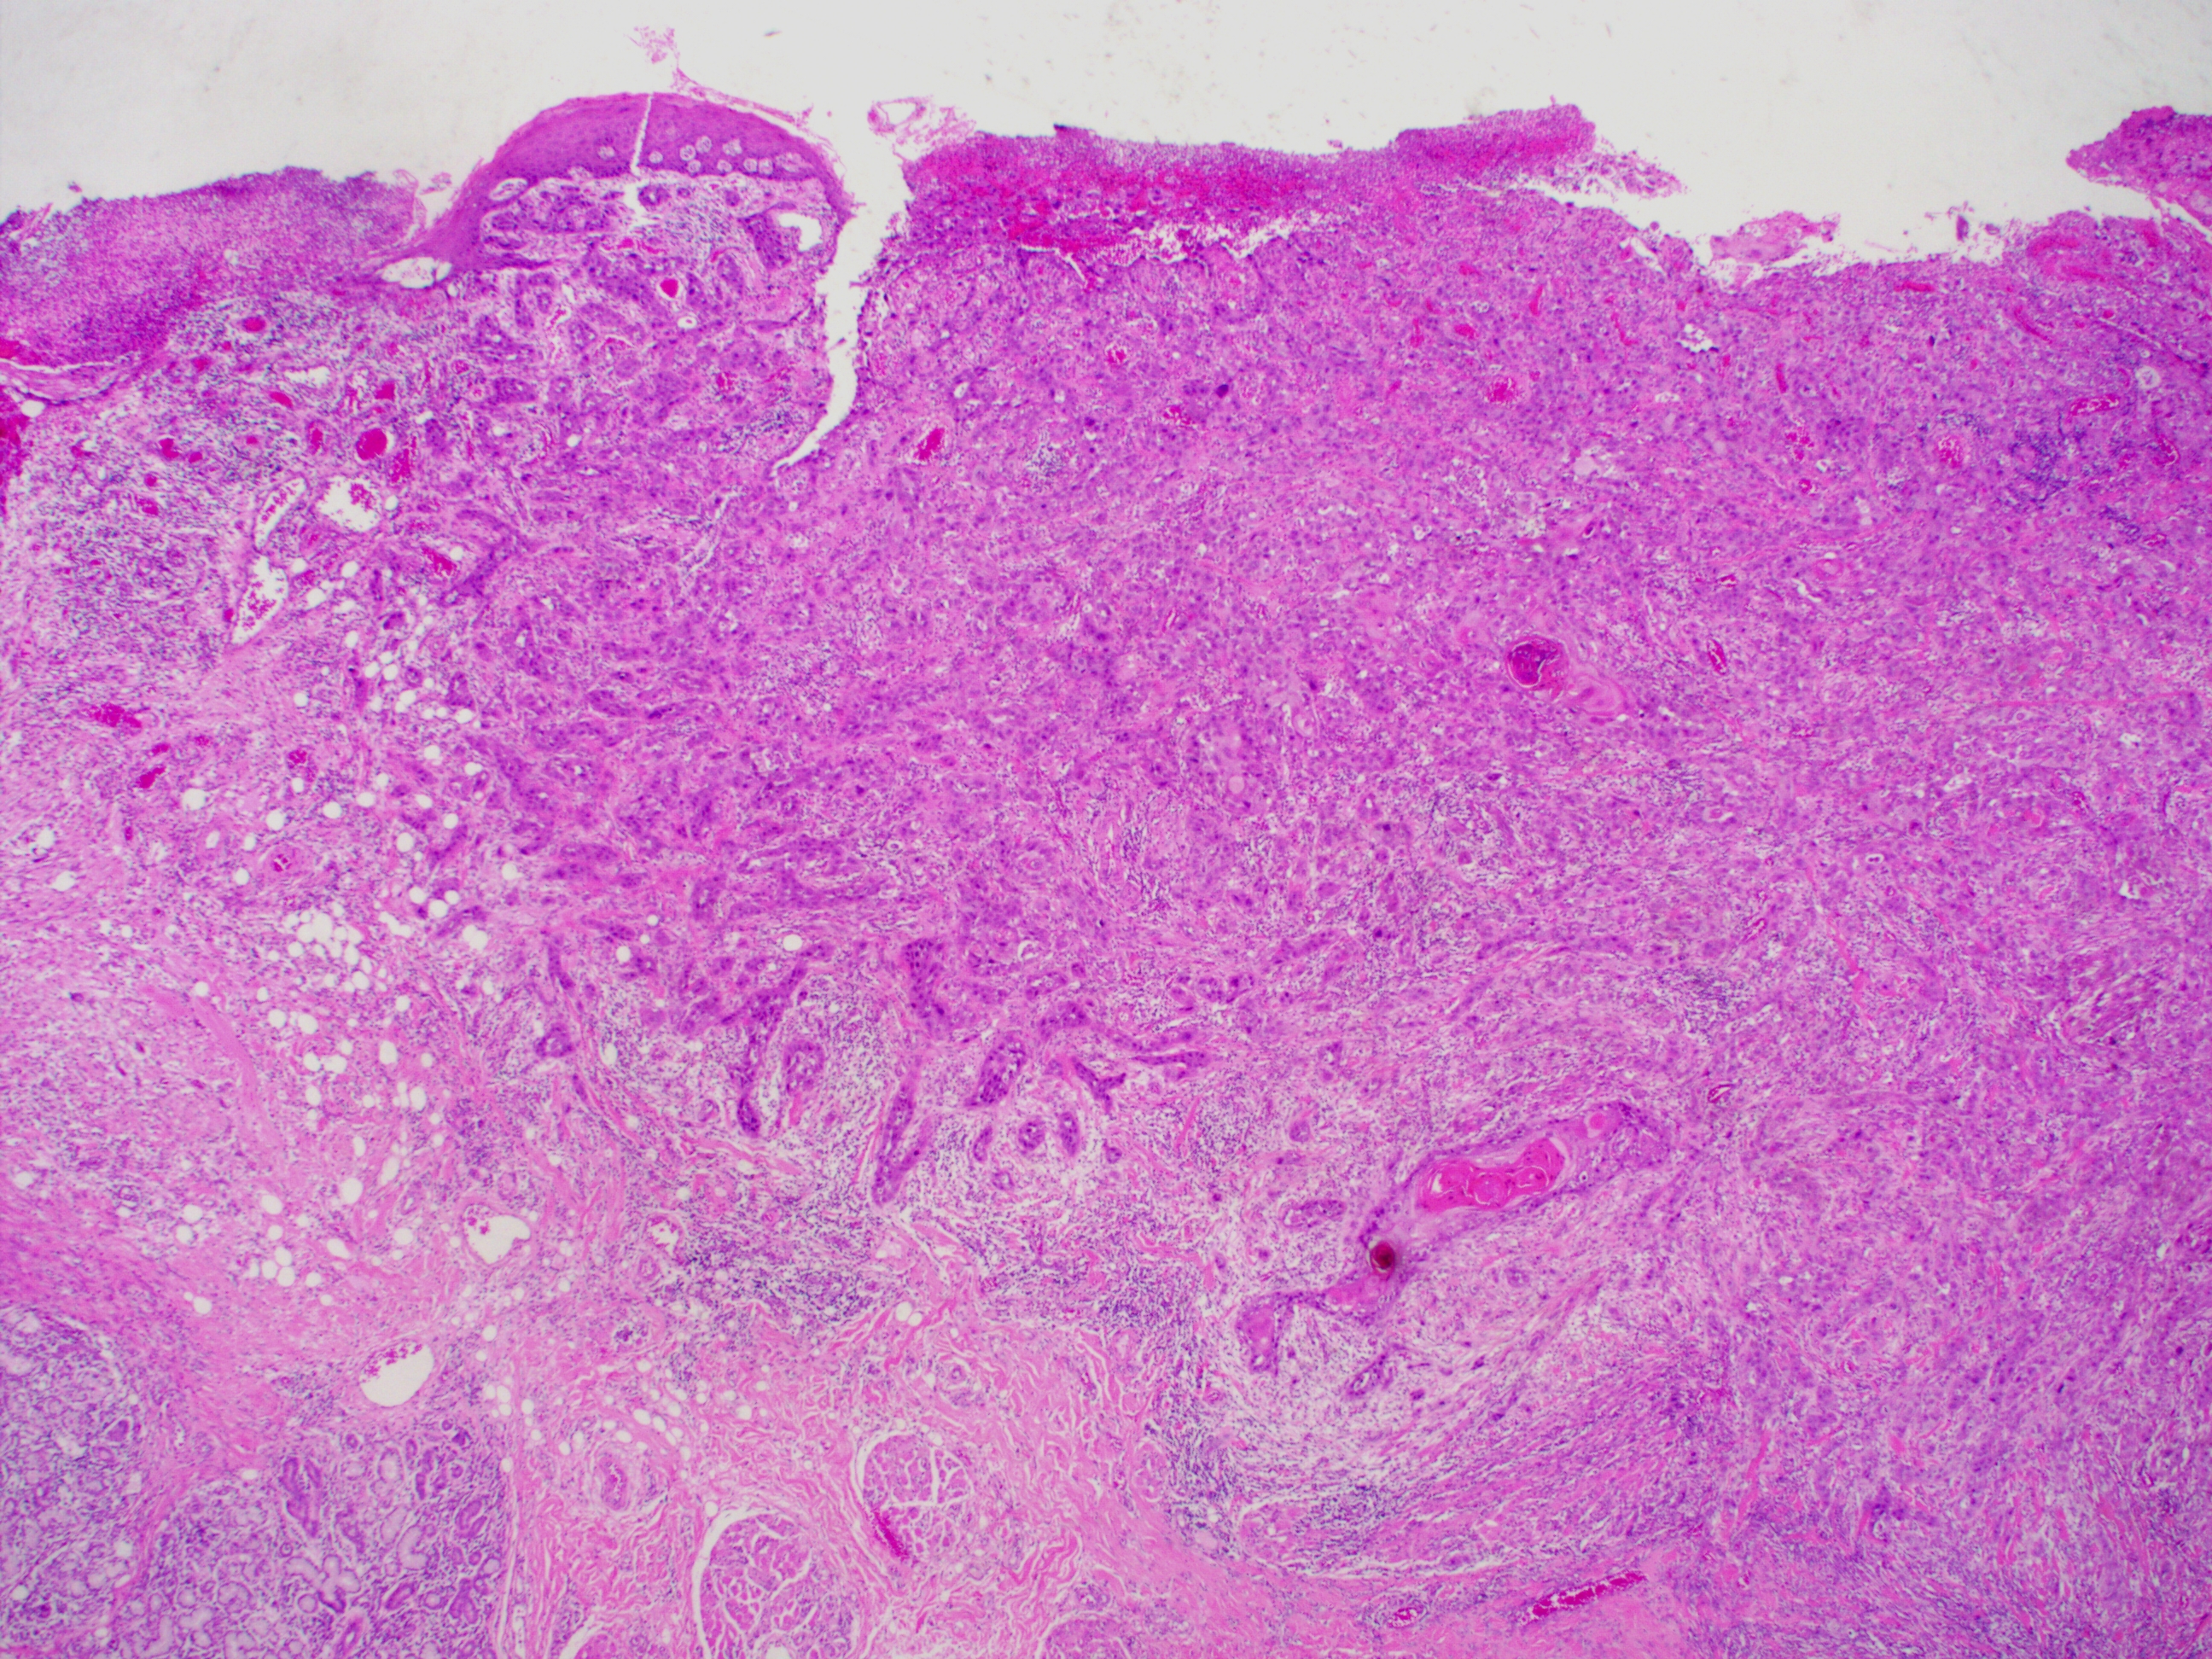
View 1: original magnification ×20.
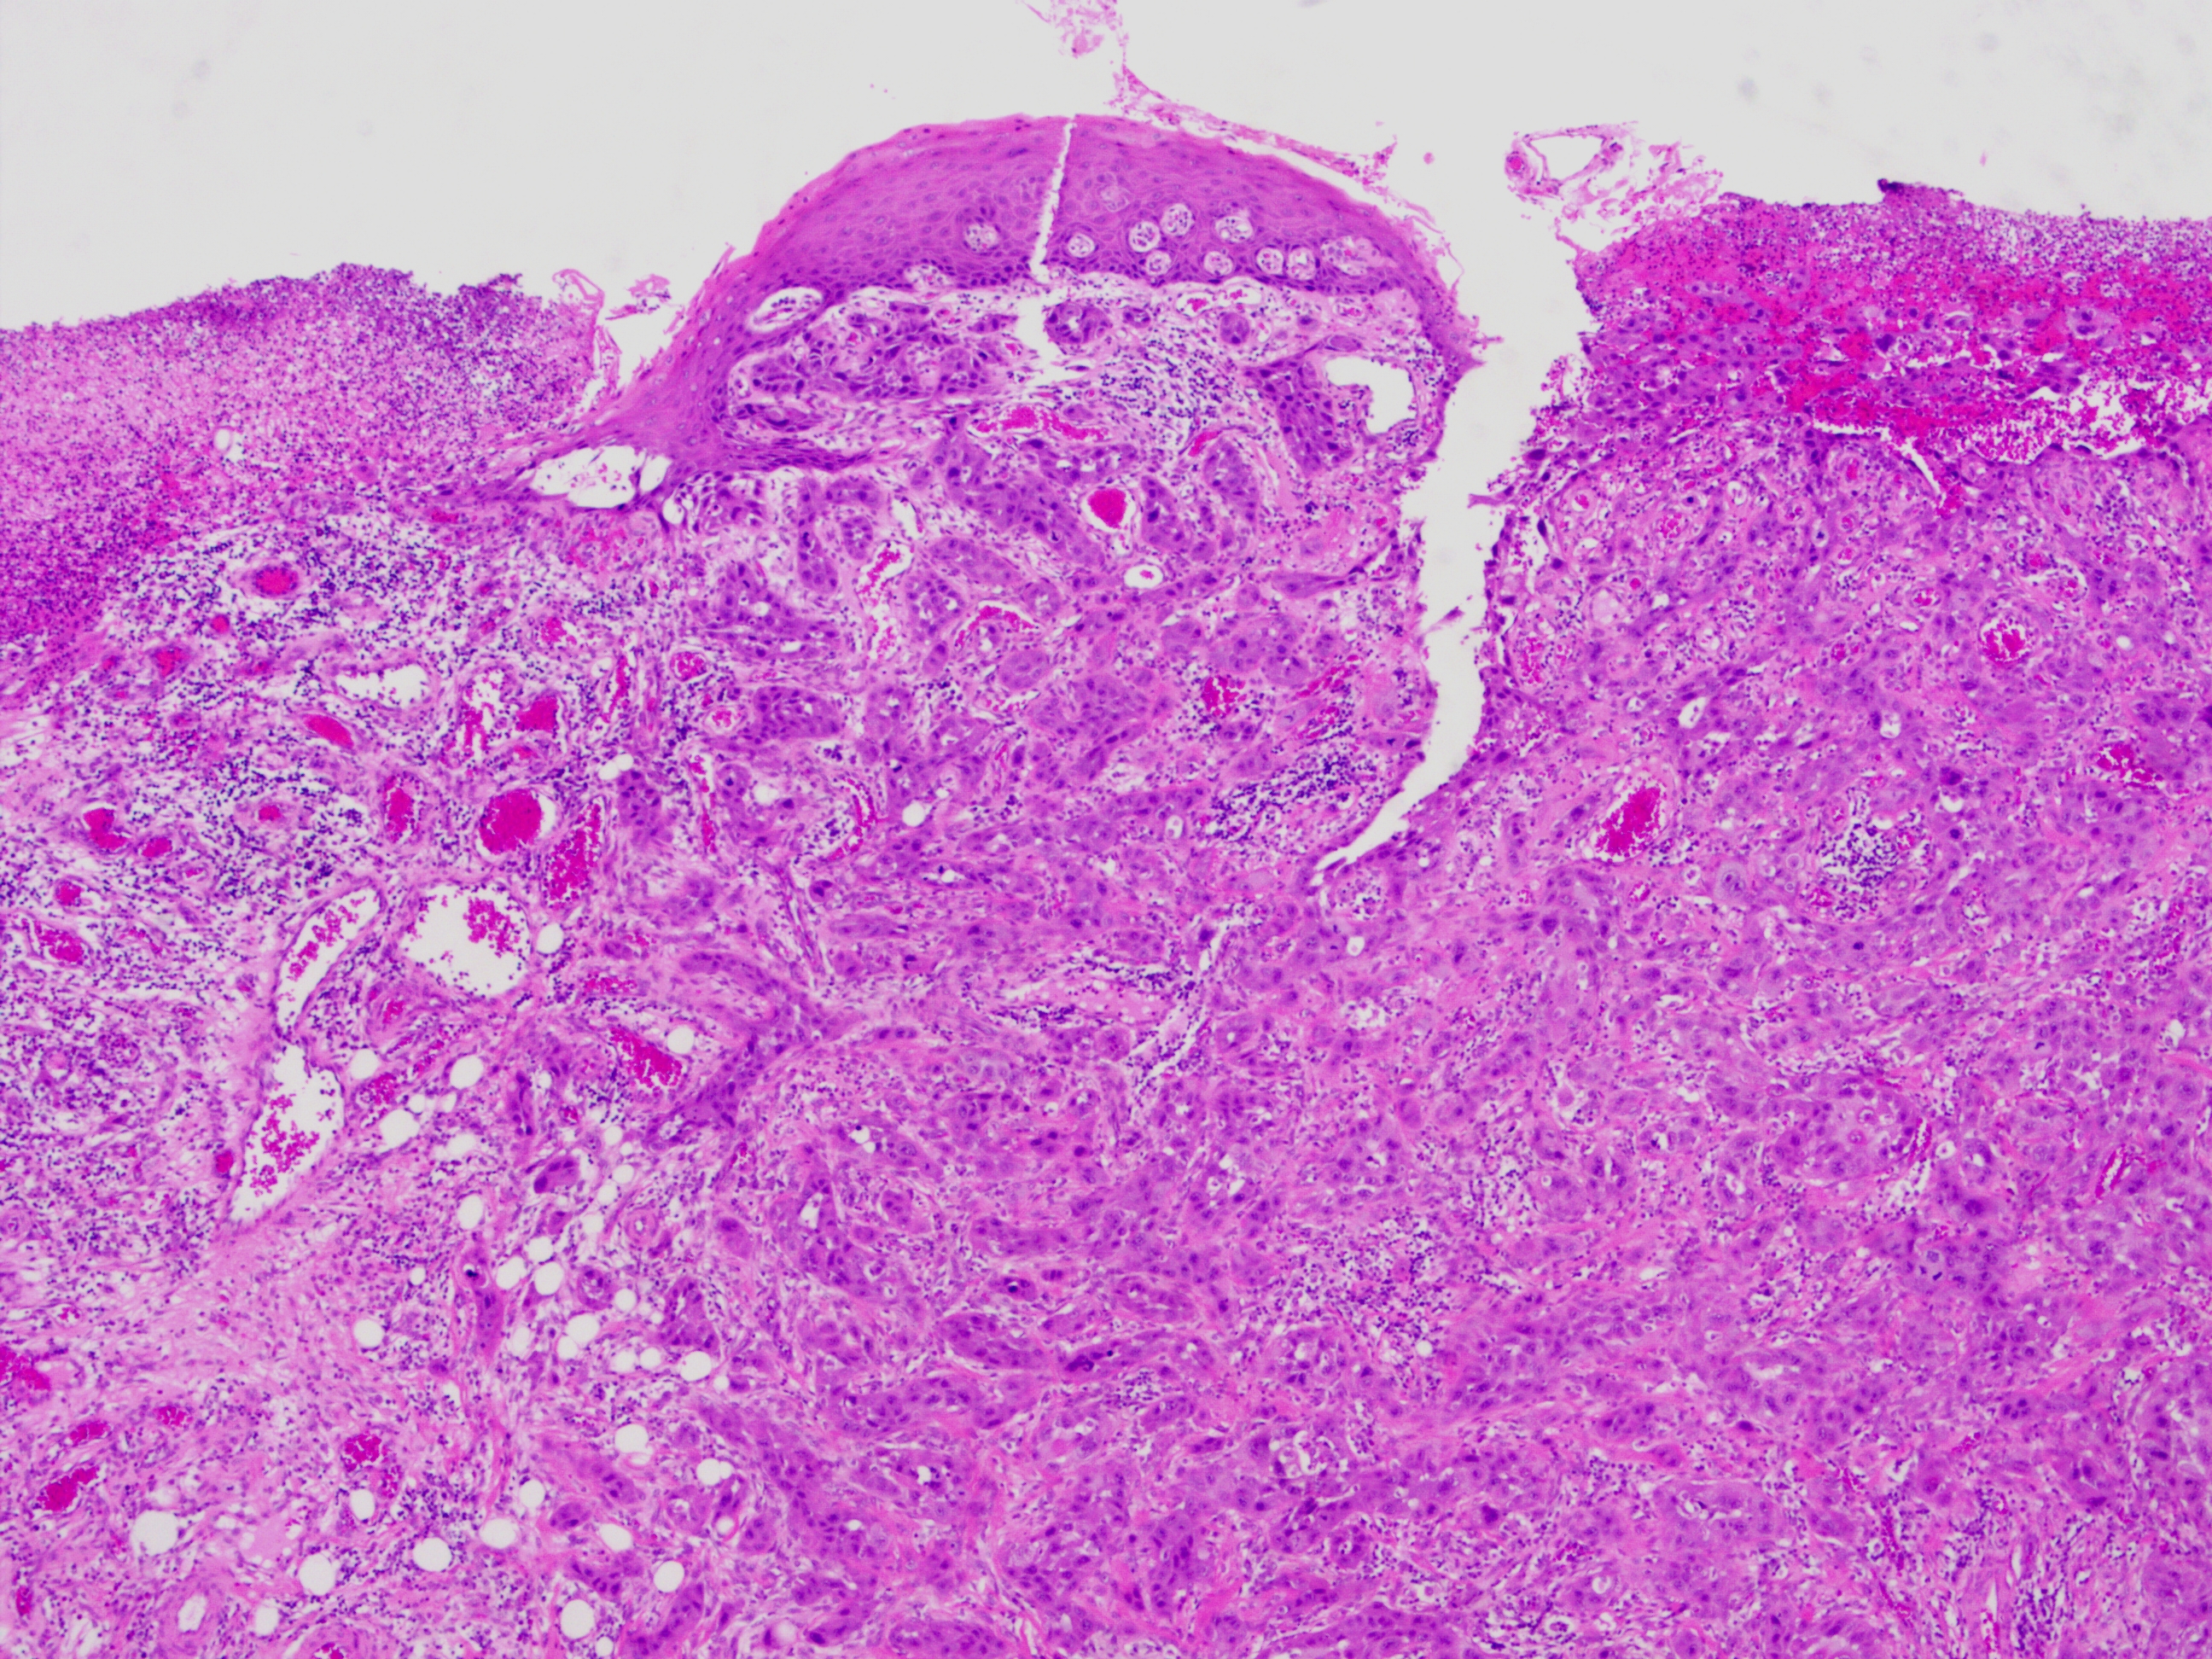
View 2: original magnification ×40.
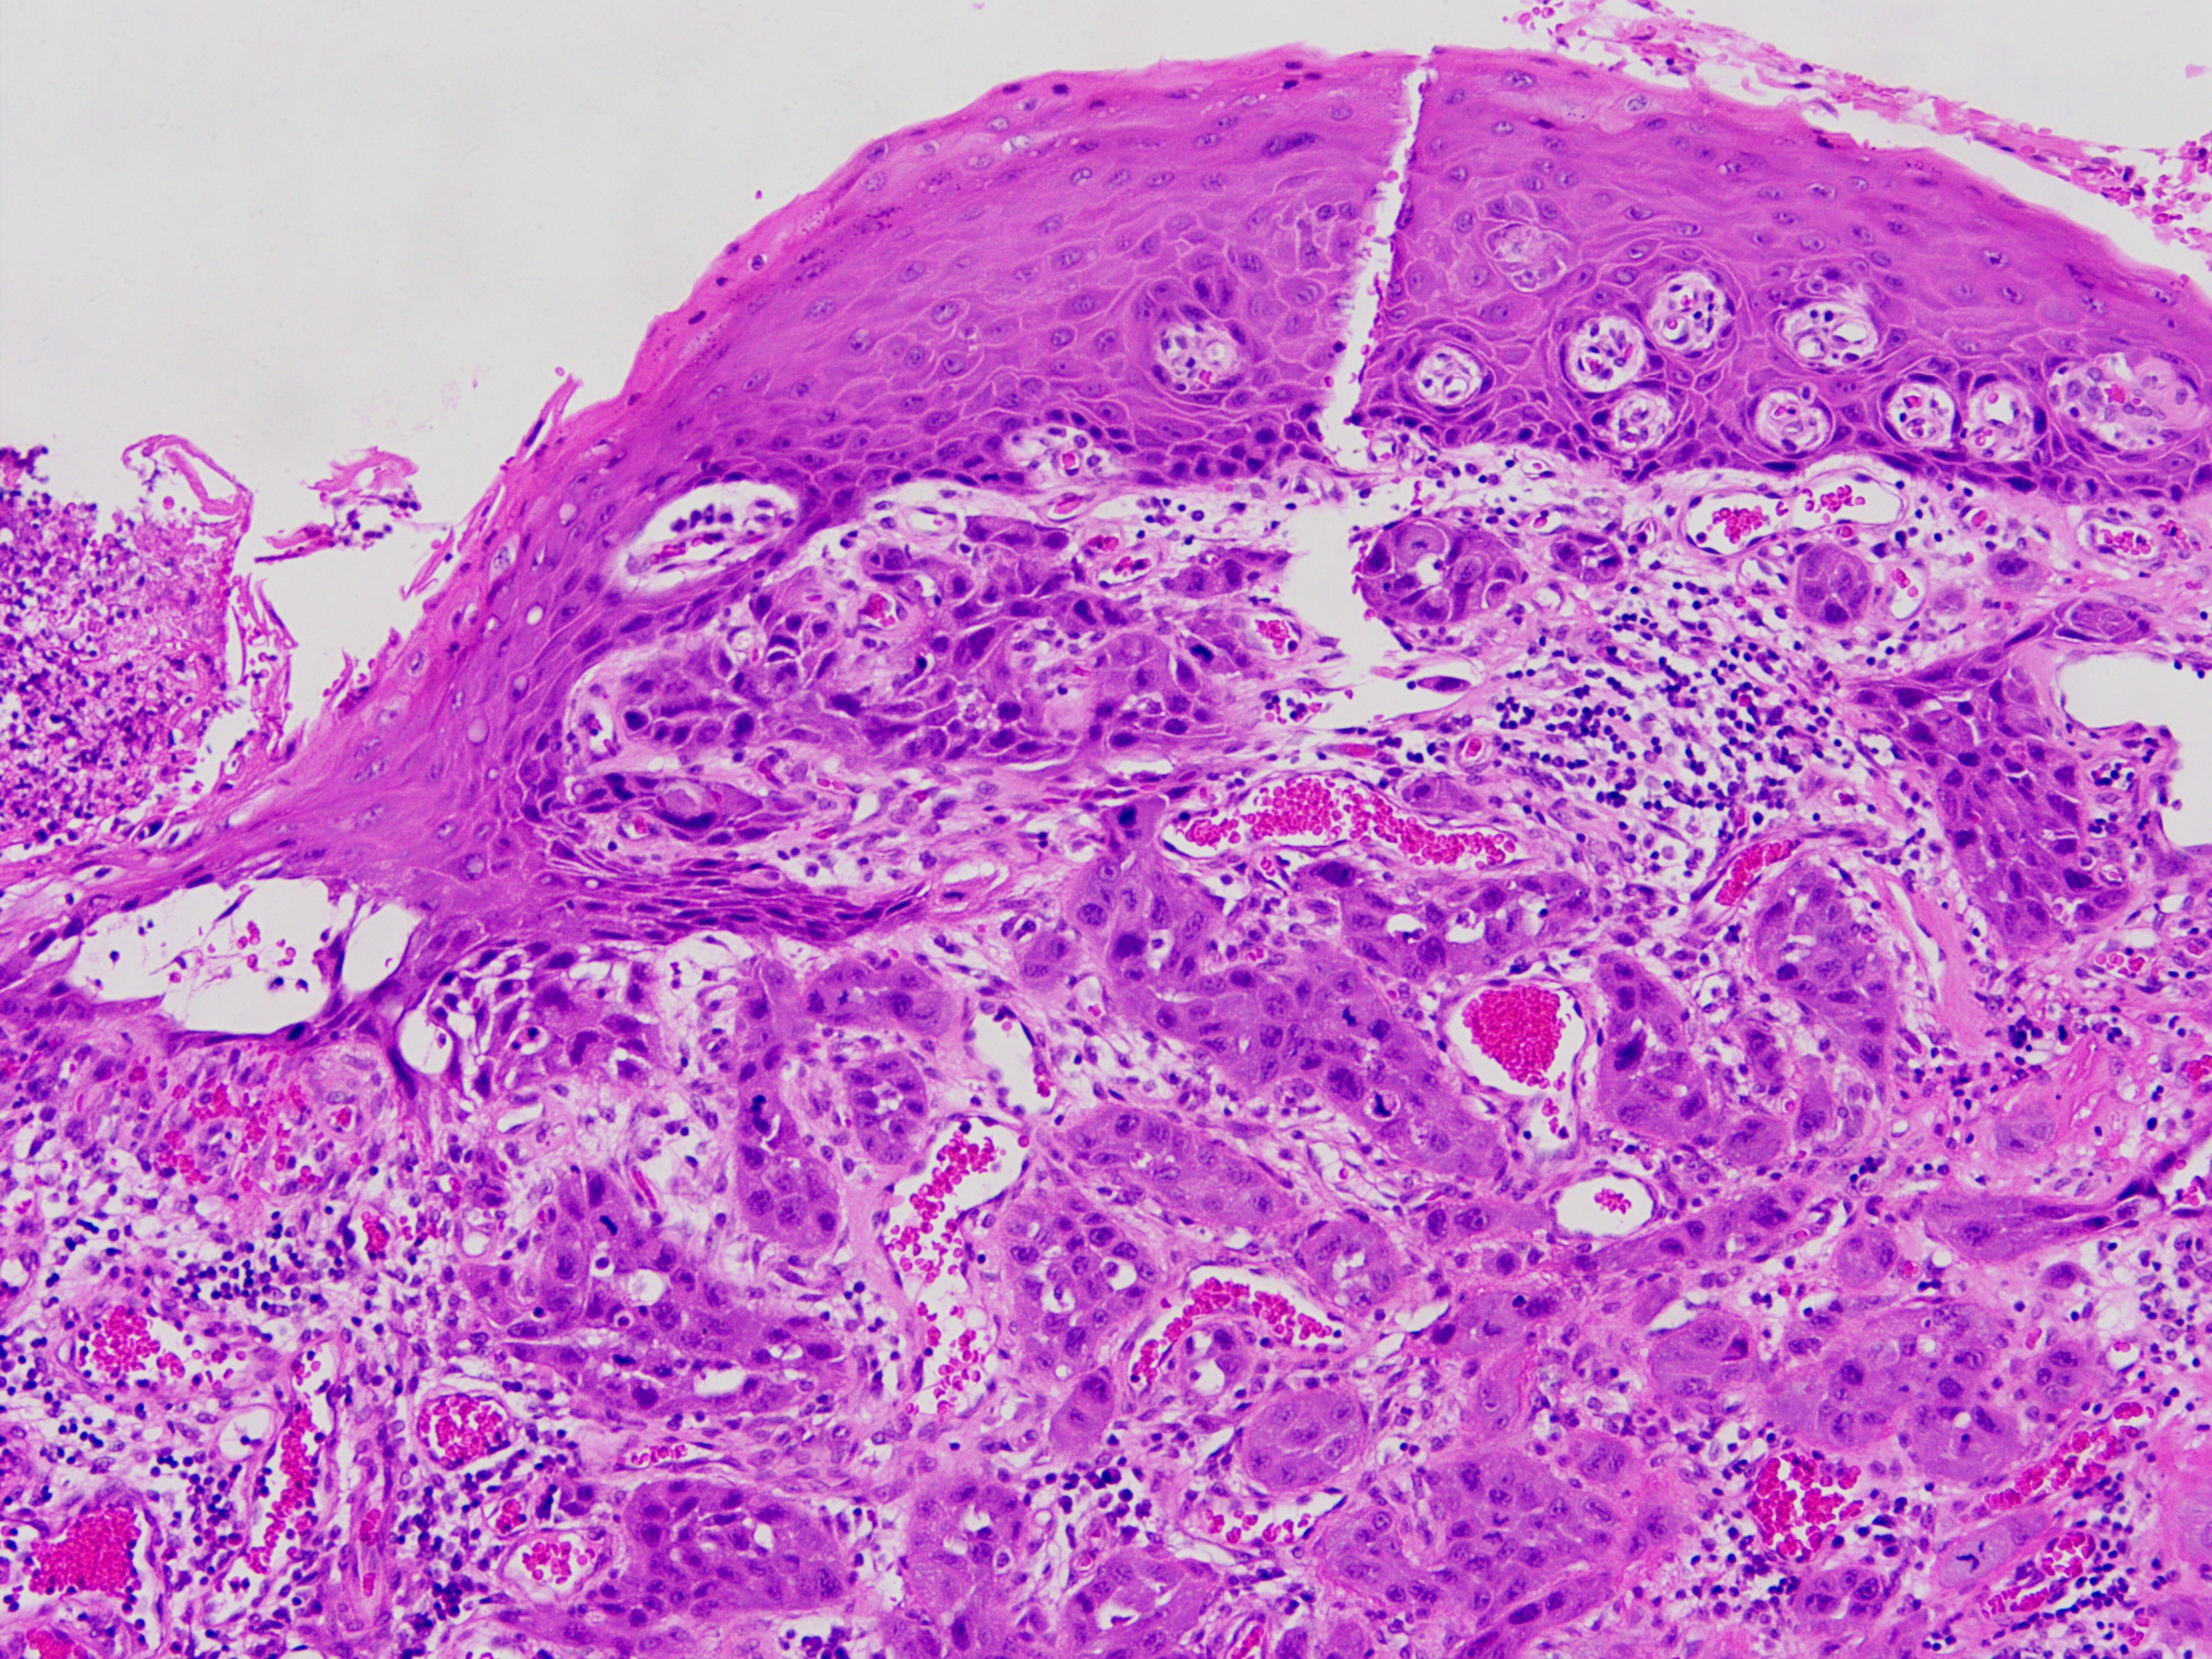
View 3: original magnification ×100.
H&E section from the gingiva or jaw showing the lesion.
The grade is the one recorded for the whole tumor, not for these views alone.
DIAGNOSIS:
Poorly differentiated oral squamous cell carcinoma.